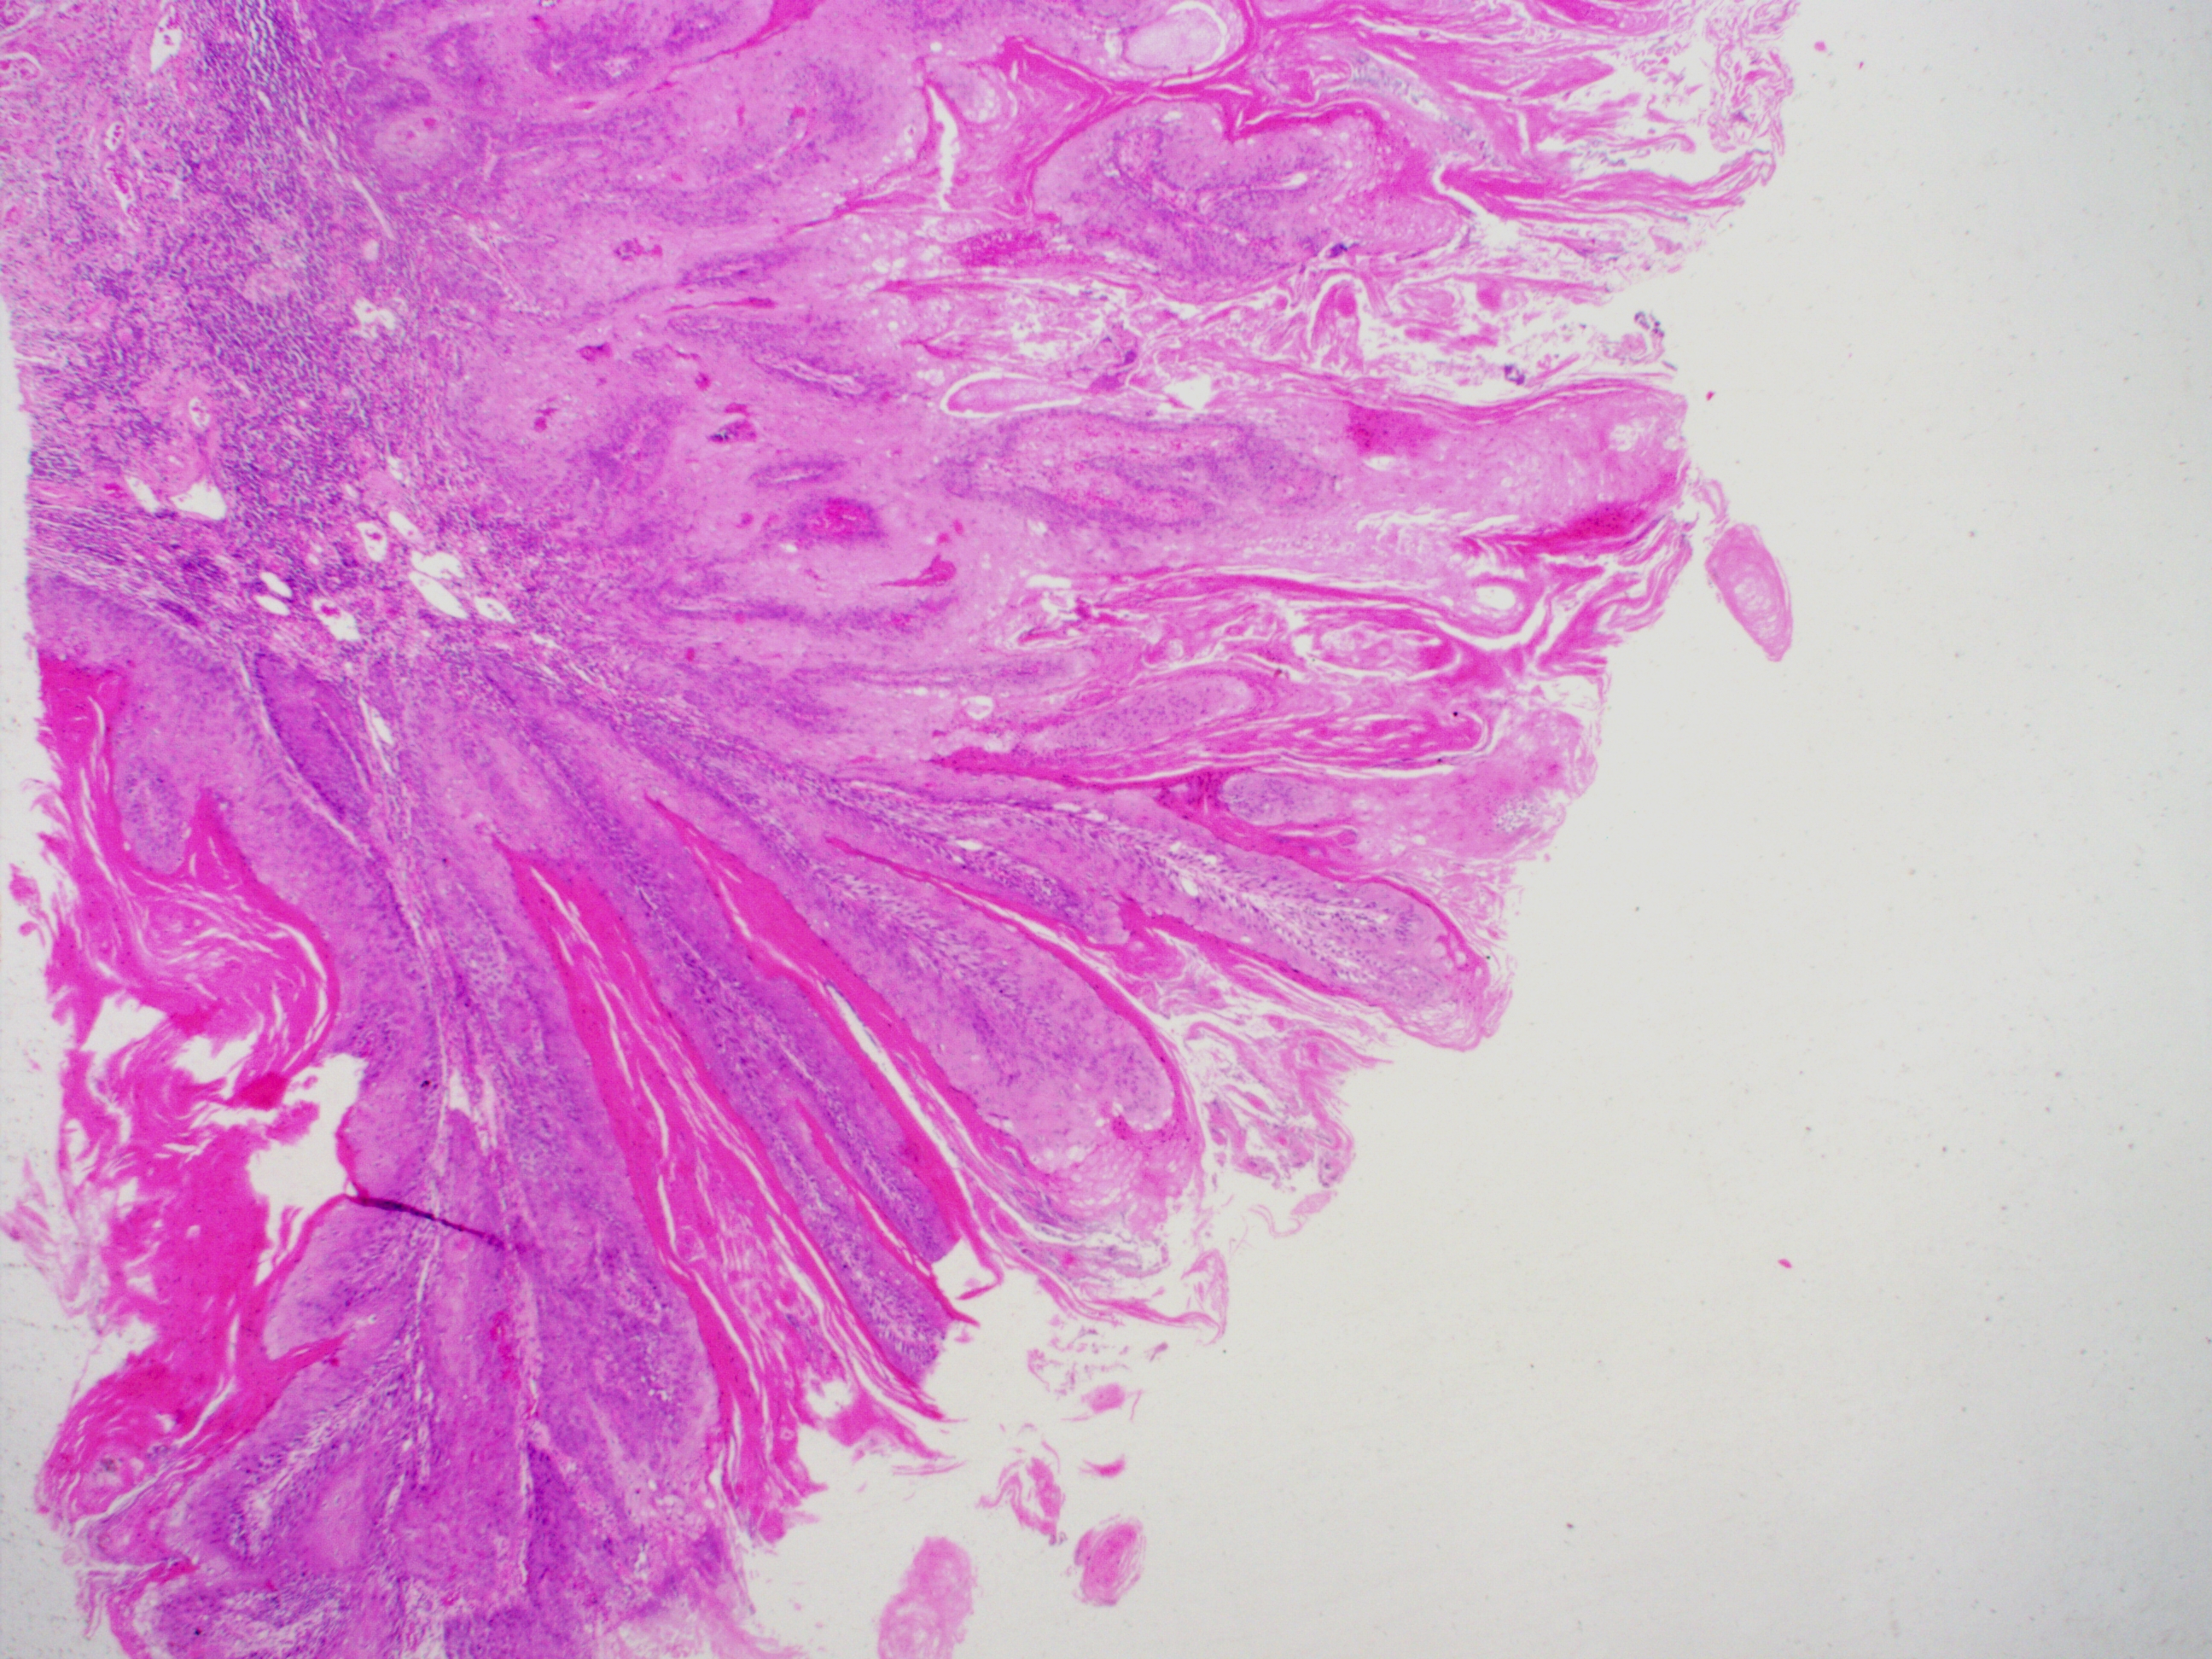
Above: total magnification 20×.
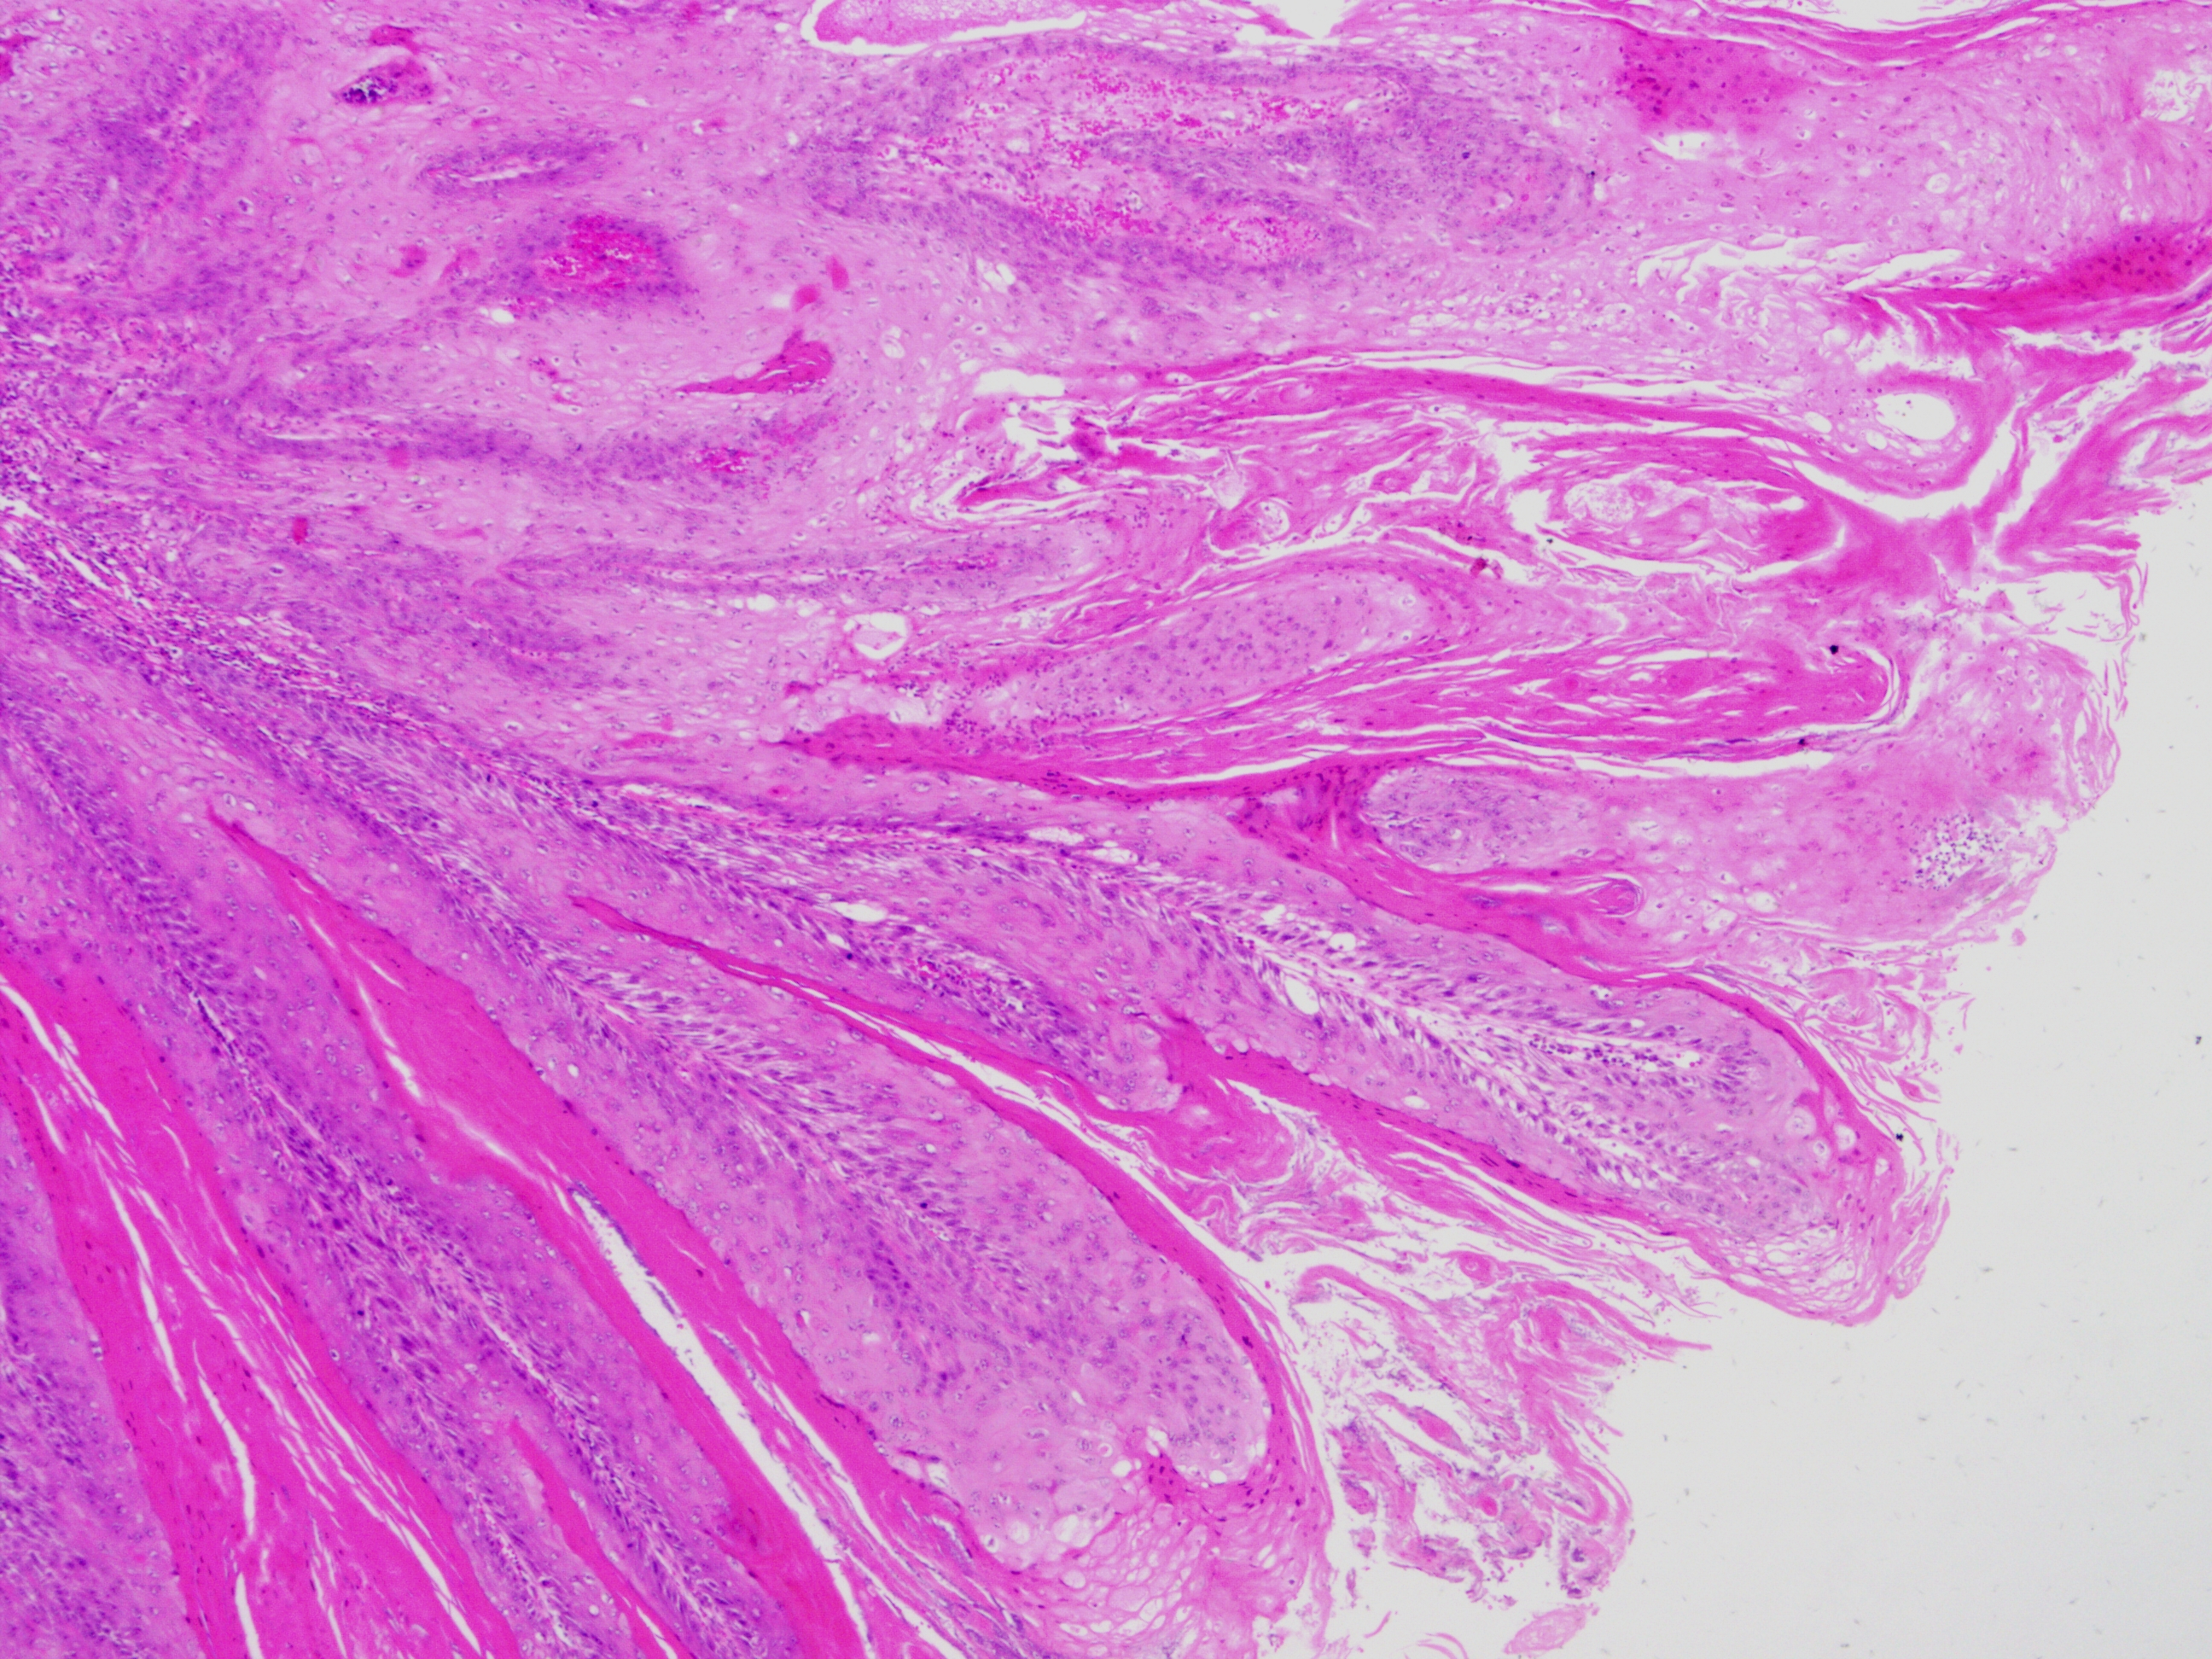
Above: total magnification 40×.
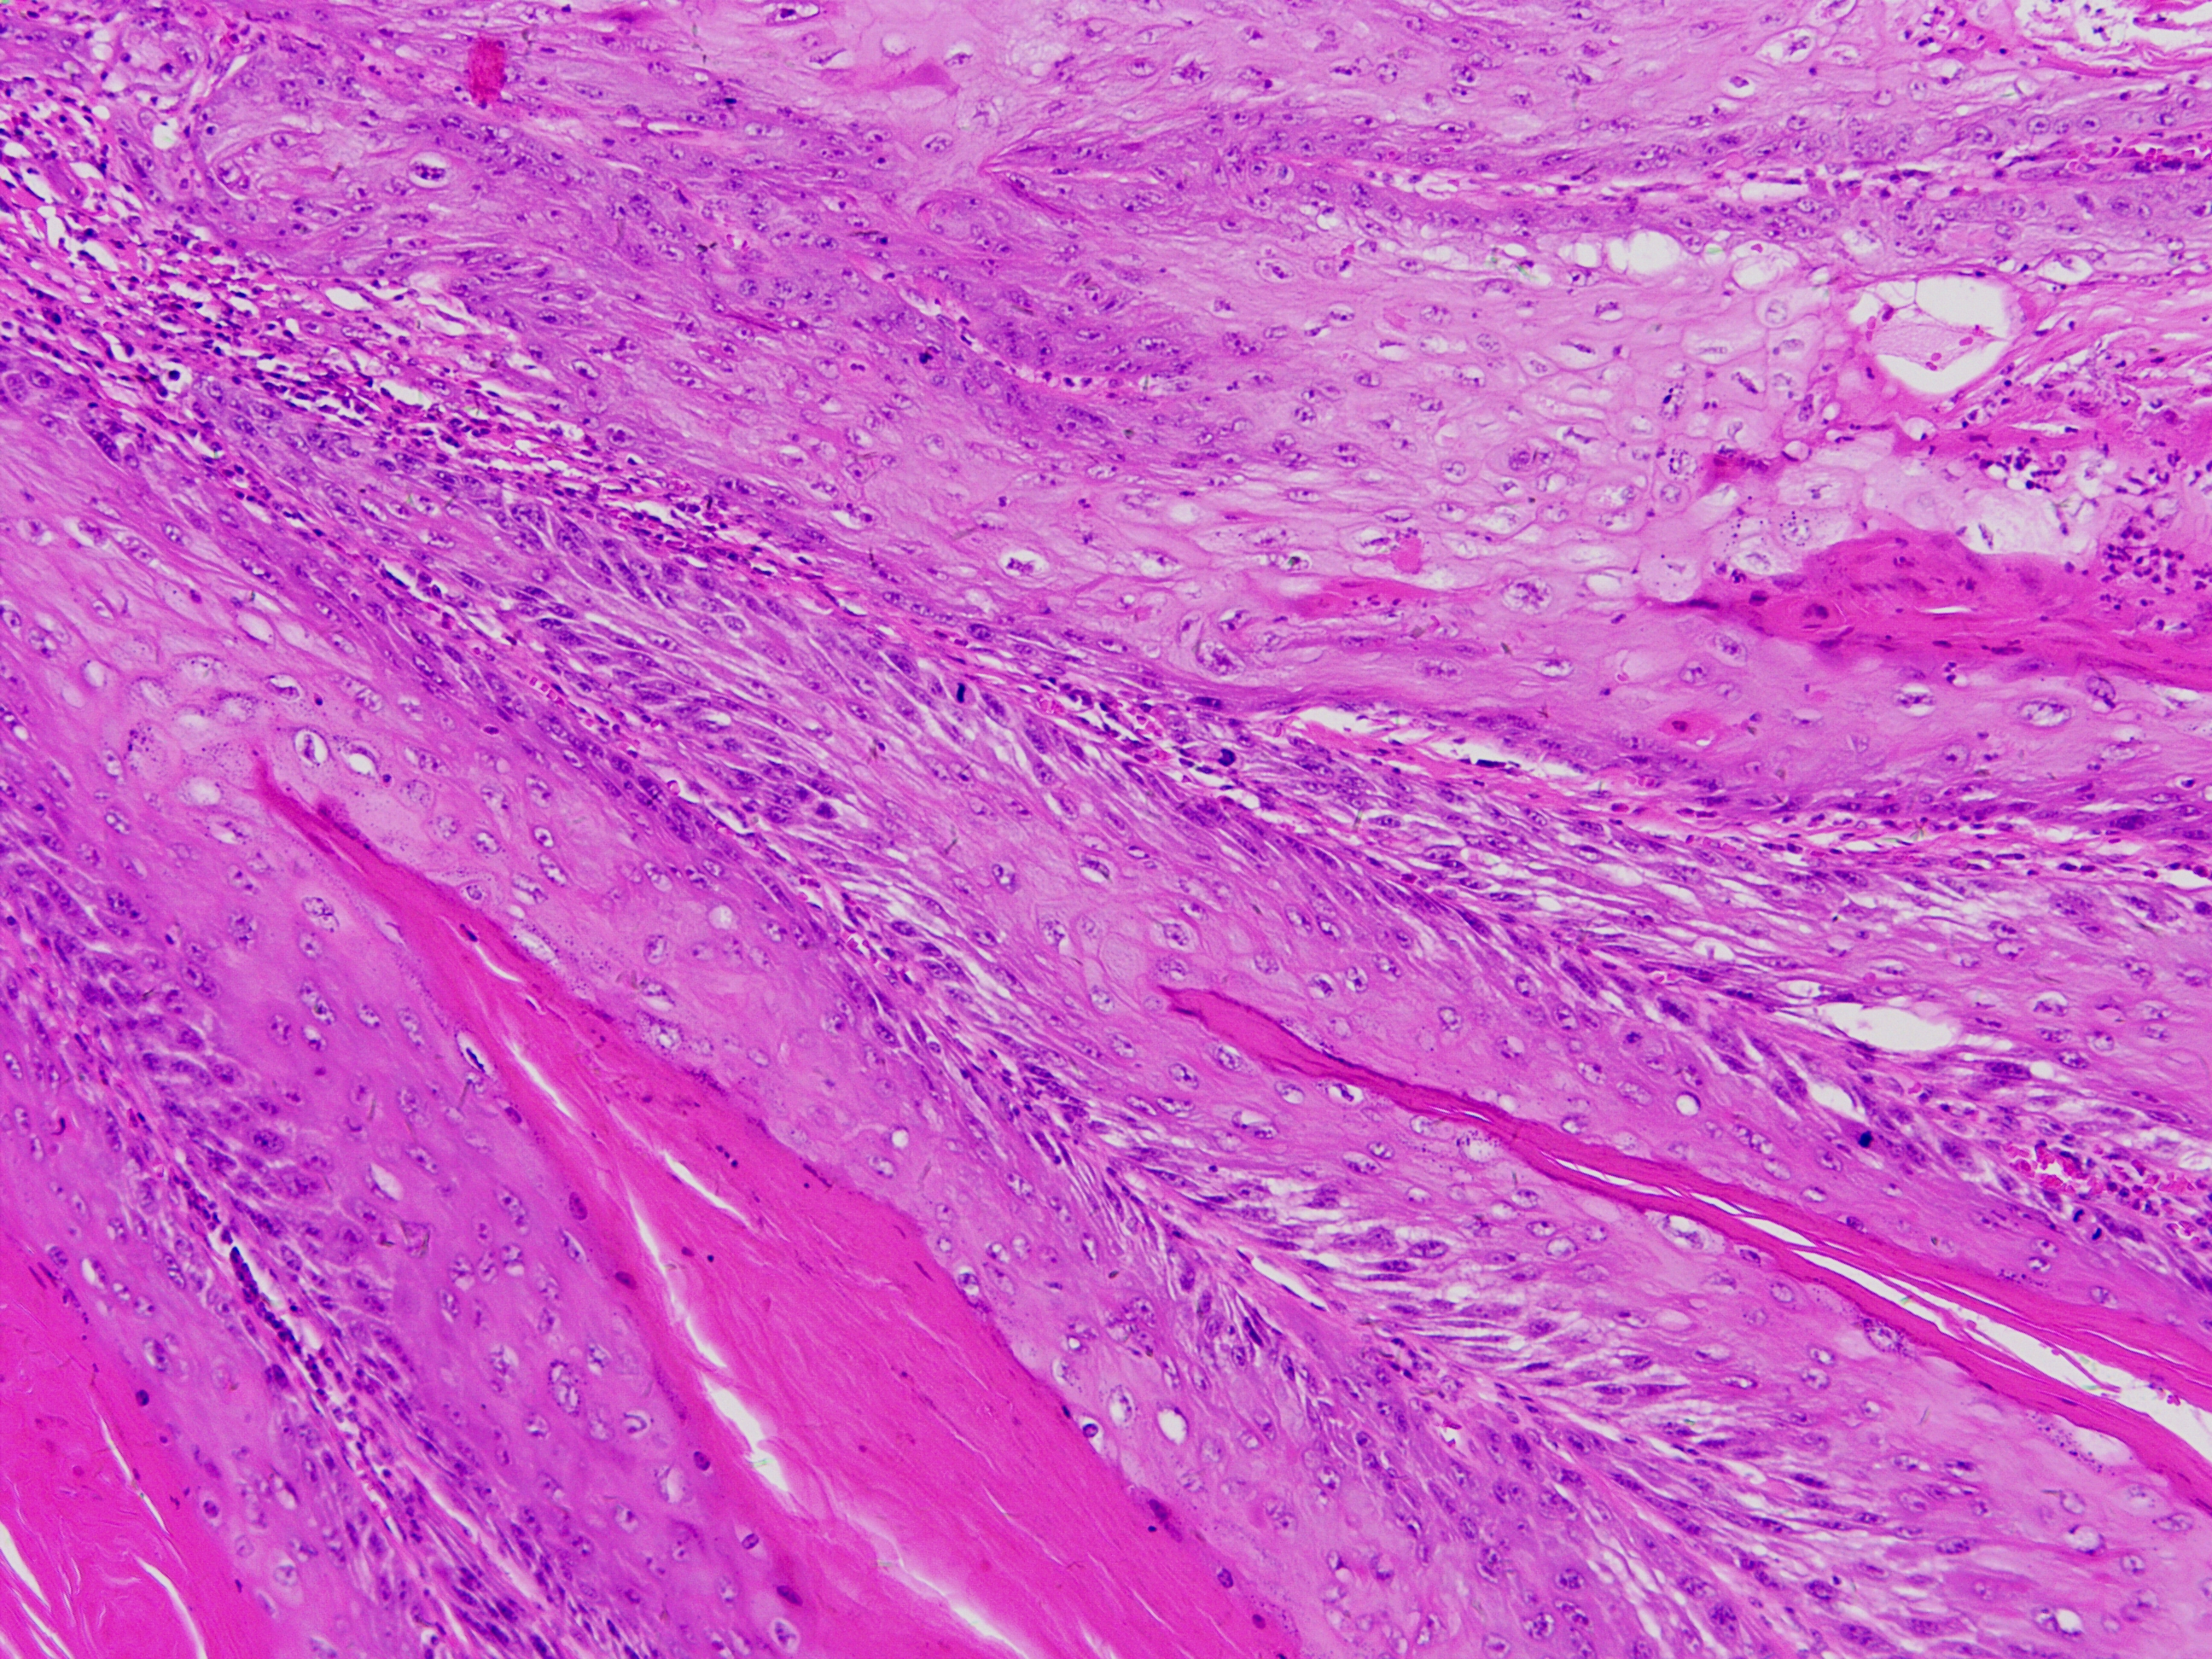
Above: total magnification 100×.
Formalin-fixed, paraffin-embedded tissue from the tongue, stained with H&E; three views of one area from the center of the lesion.
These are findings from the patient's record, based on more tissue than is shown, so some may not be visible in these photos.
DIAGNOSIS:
Well differentiated squamous cell carcinoma of the tongue.
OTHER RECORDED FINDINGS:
There is no record of perineural invasion (PNI), vascular invasion or metastasis to head and neck lymph nodes. The surgical margin was recorded as clear of tumor.